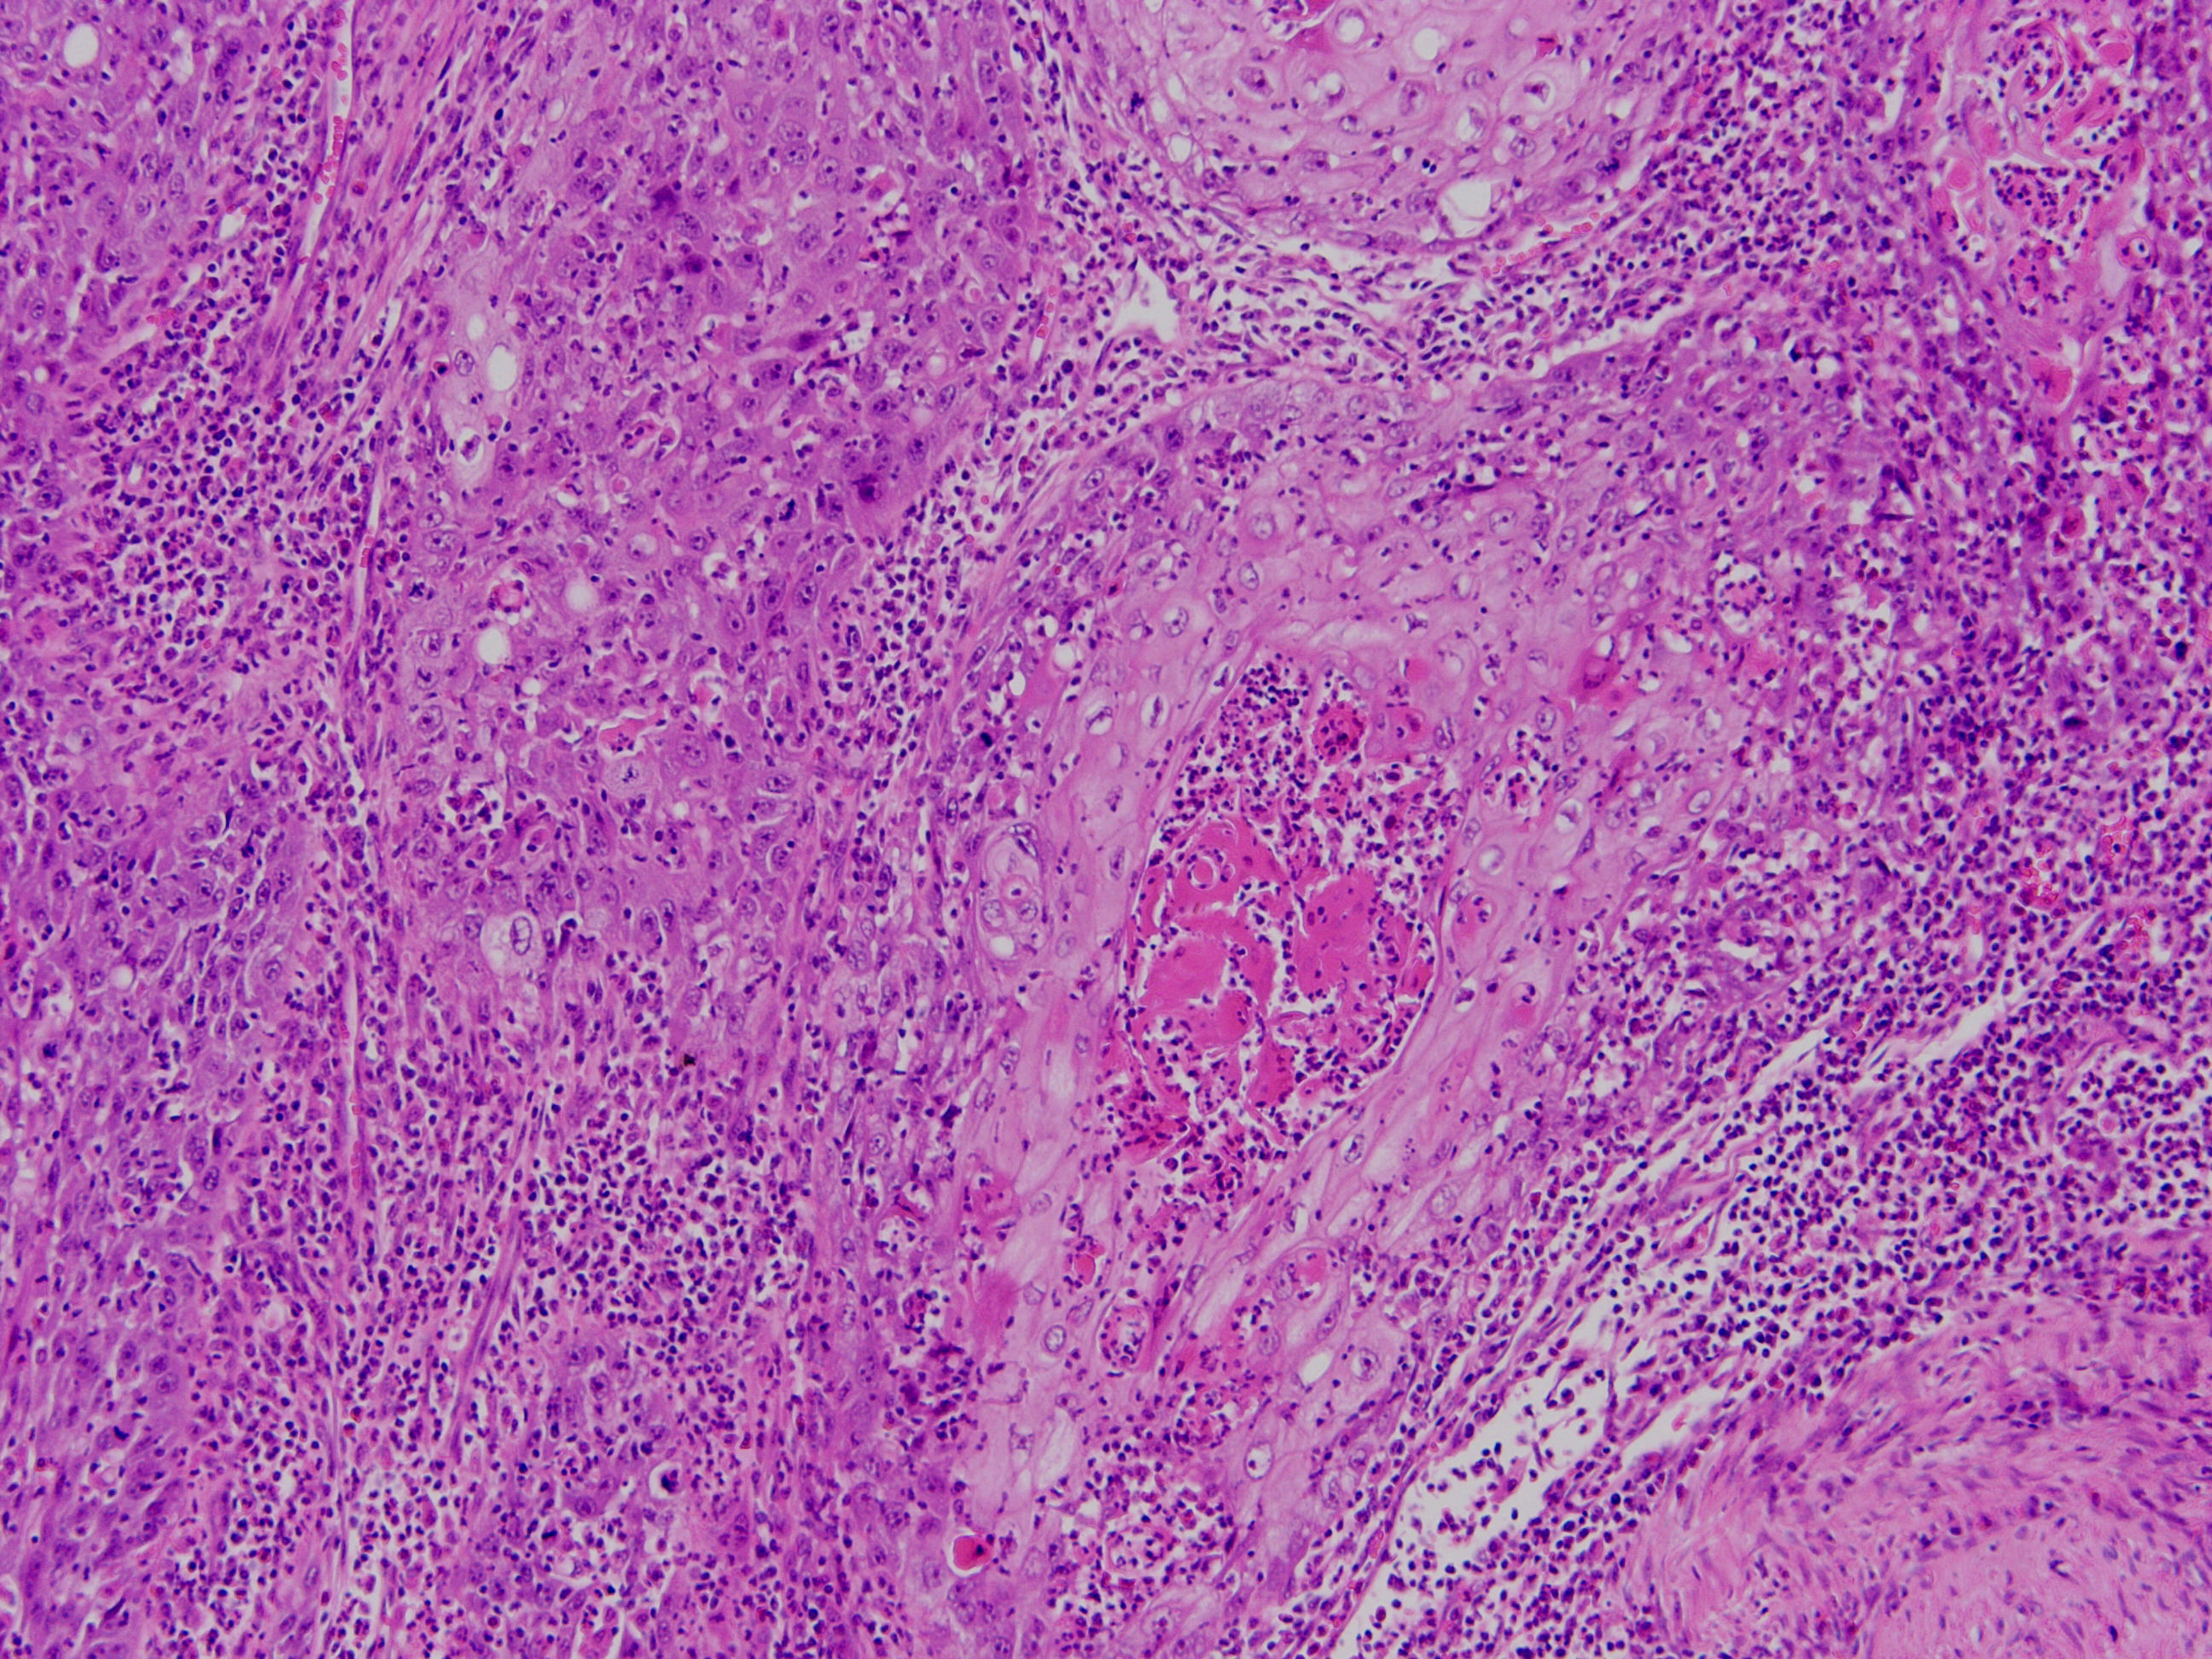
(H&E, total magnification 100×)
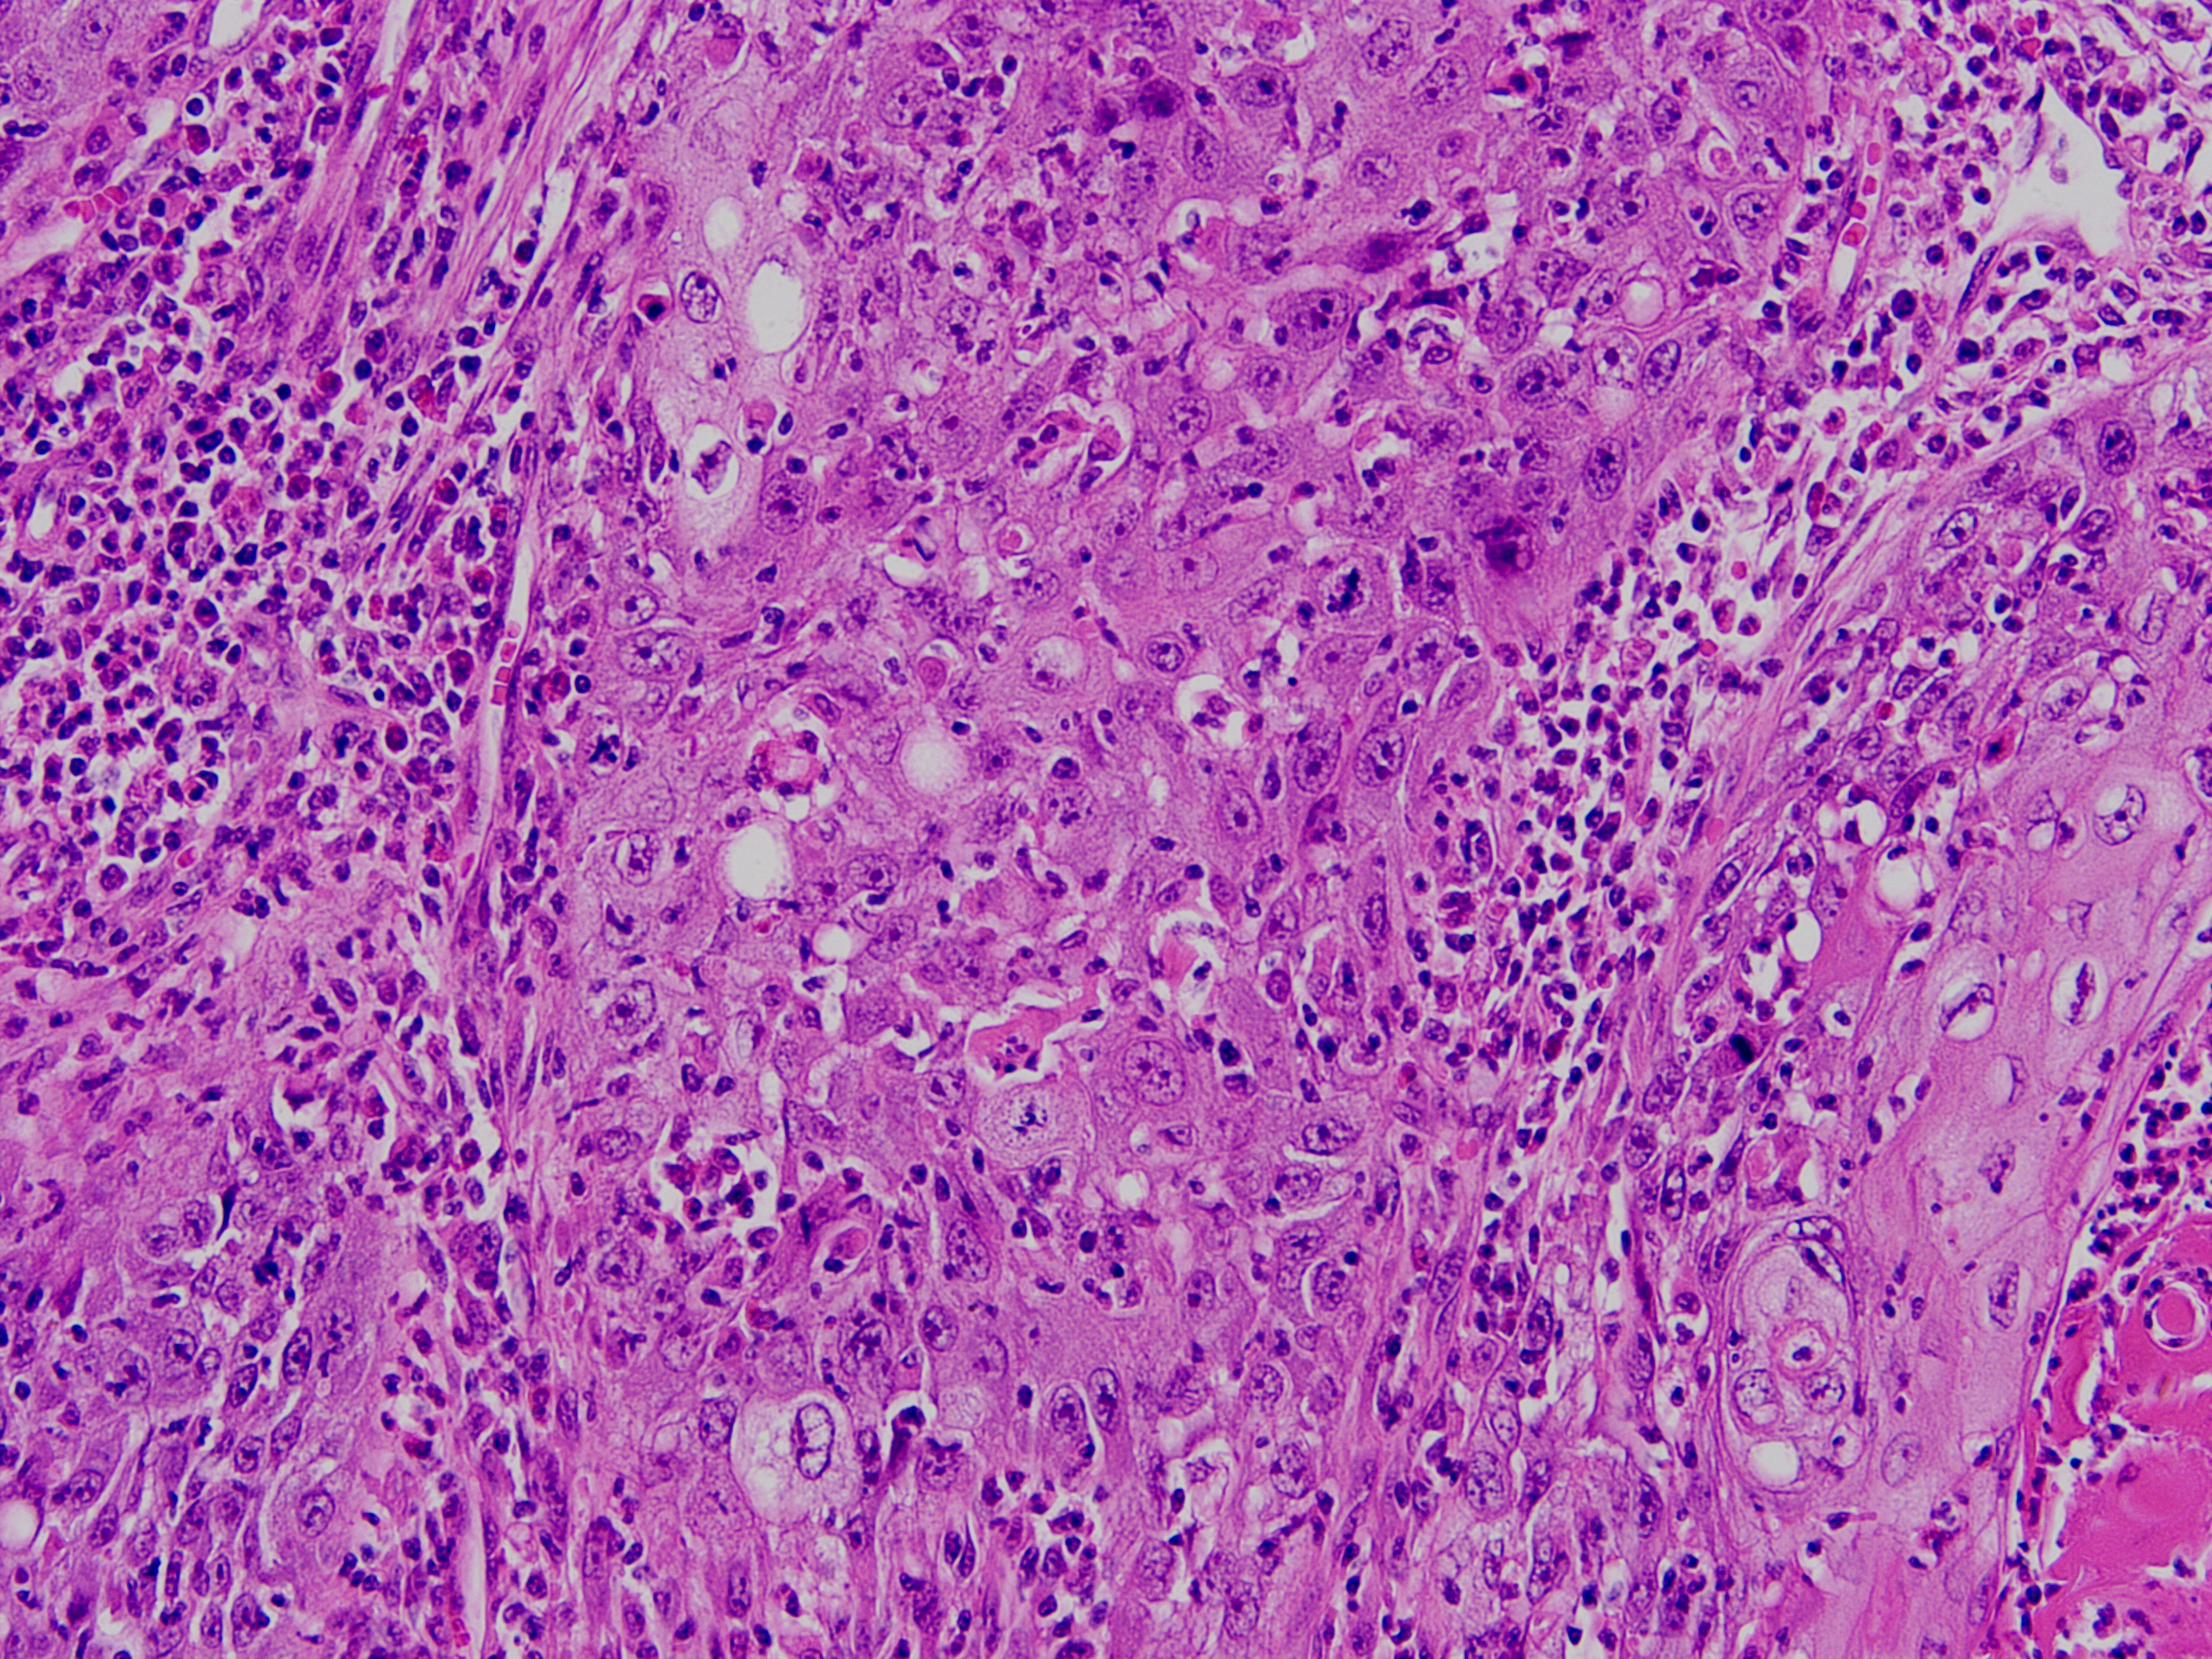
(H&E, total magnification 200×)
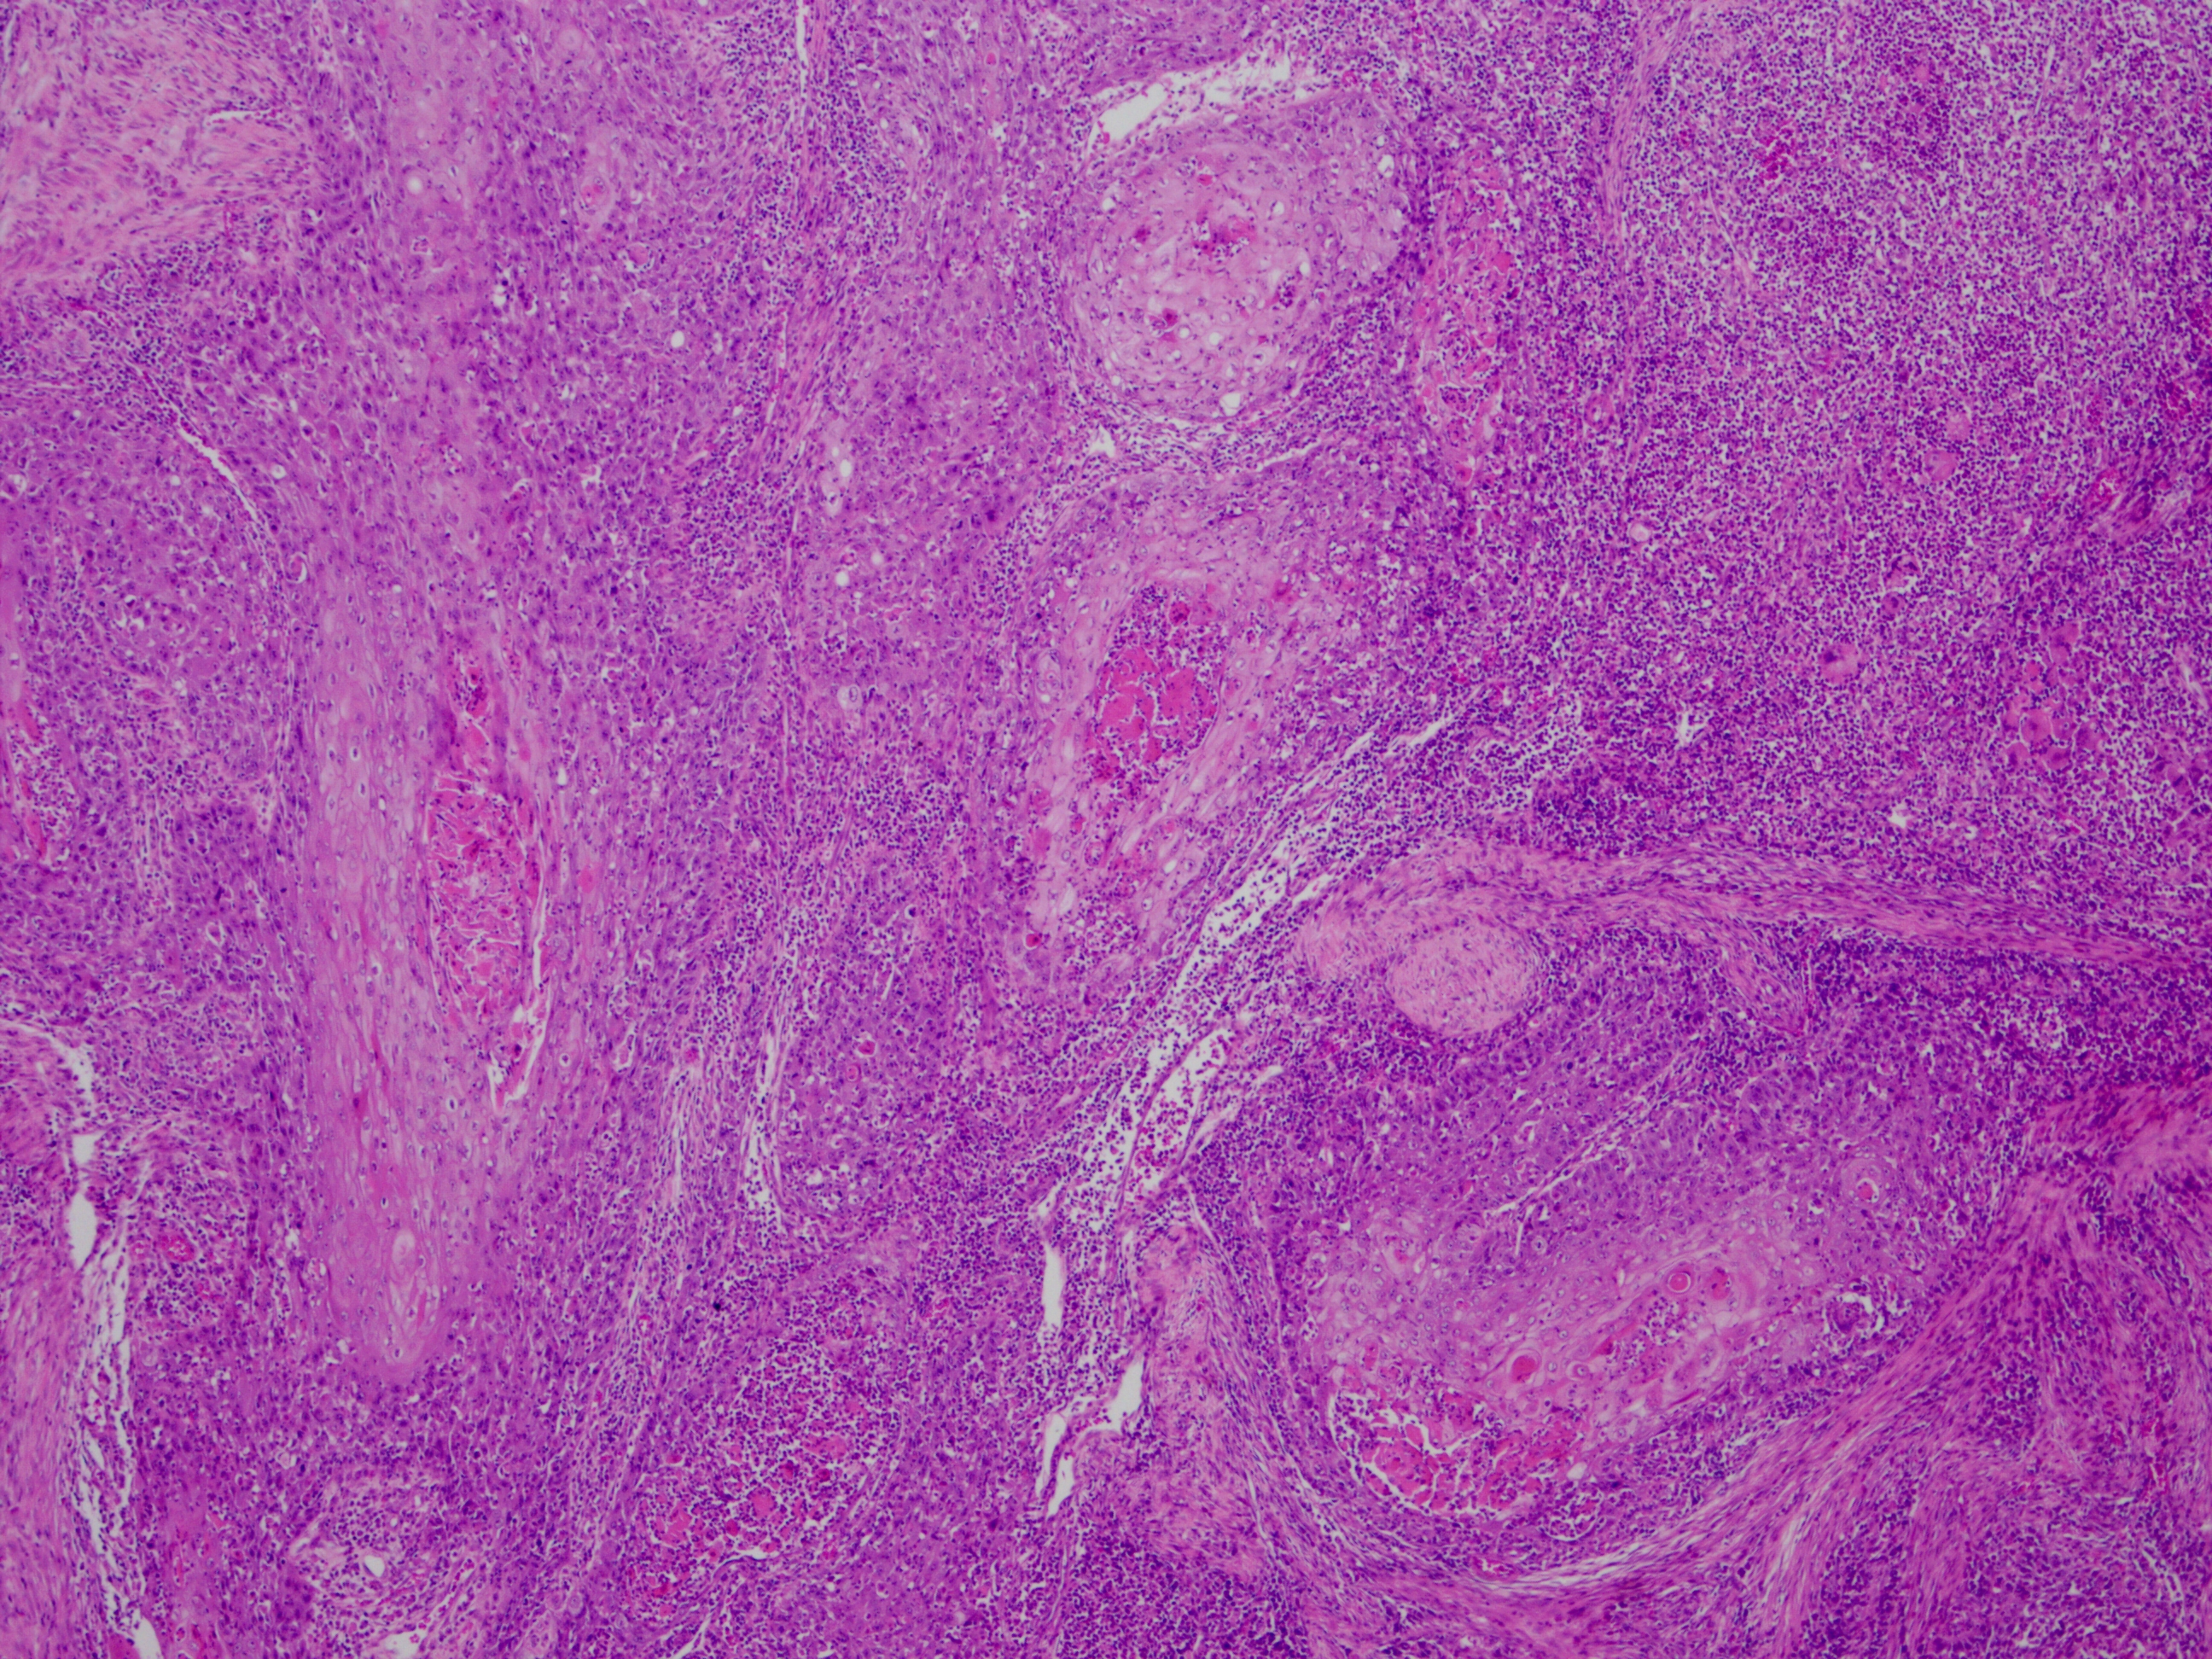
(H&E, total magnification 40×)
Light microscopy, hematoxylin and eosin stain, tissue from the oropharynx or palate. In view is the core of the tumor.
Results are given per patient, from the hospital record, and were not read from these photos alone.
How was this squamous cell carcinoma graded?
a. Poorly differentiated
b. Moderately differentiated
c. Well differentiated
Answer: b. Moderately differentiated.
The record also documents metastasis to head and neck lymph nodes. There is no record of perineural invasion (PNI) or vascular invasion. The resection margin was positive.